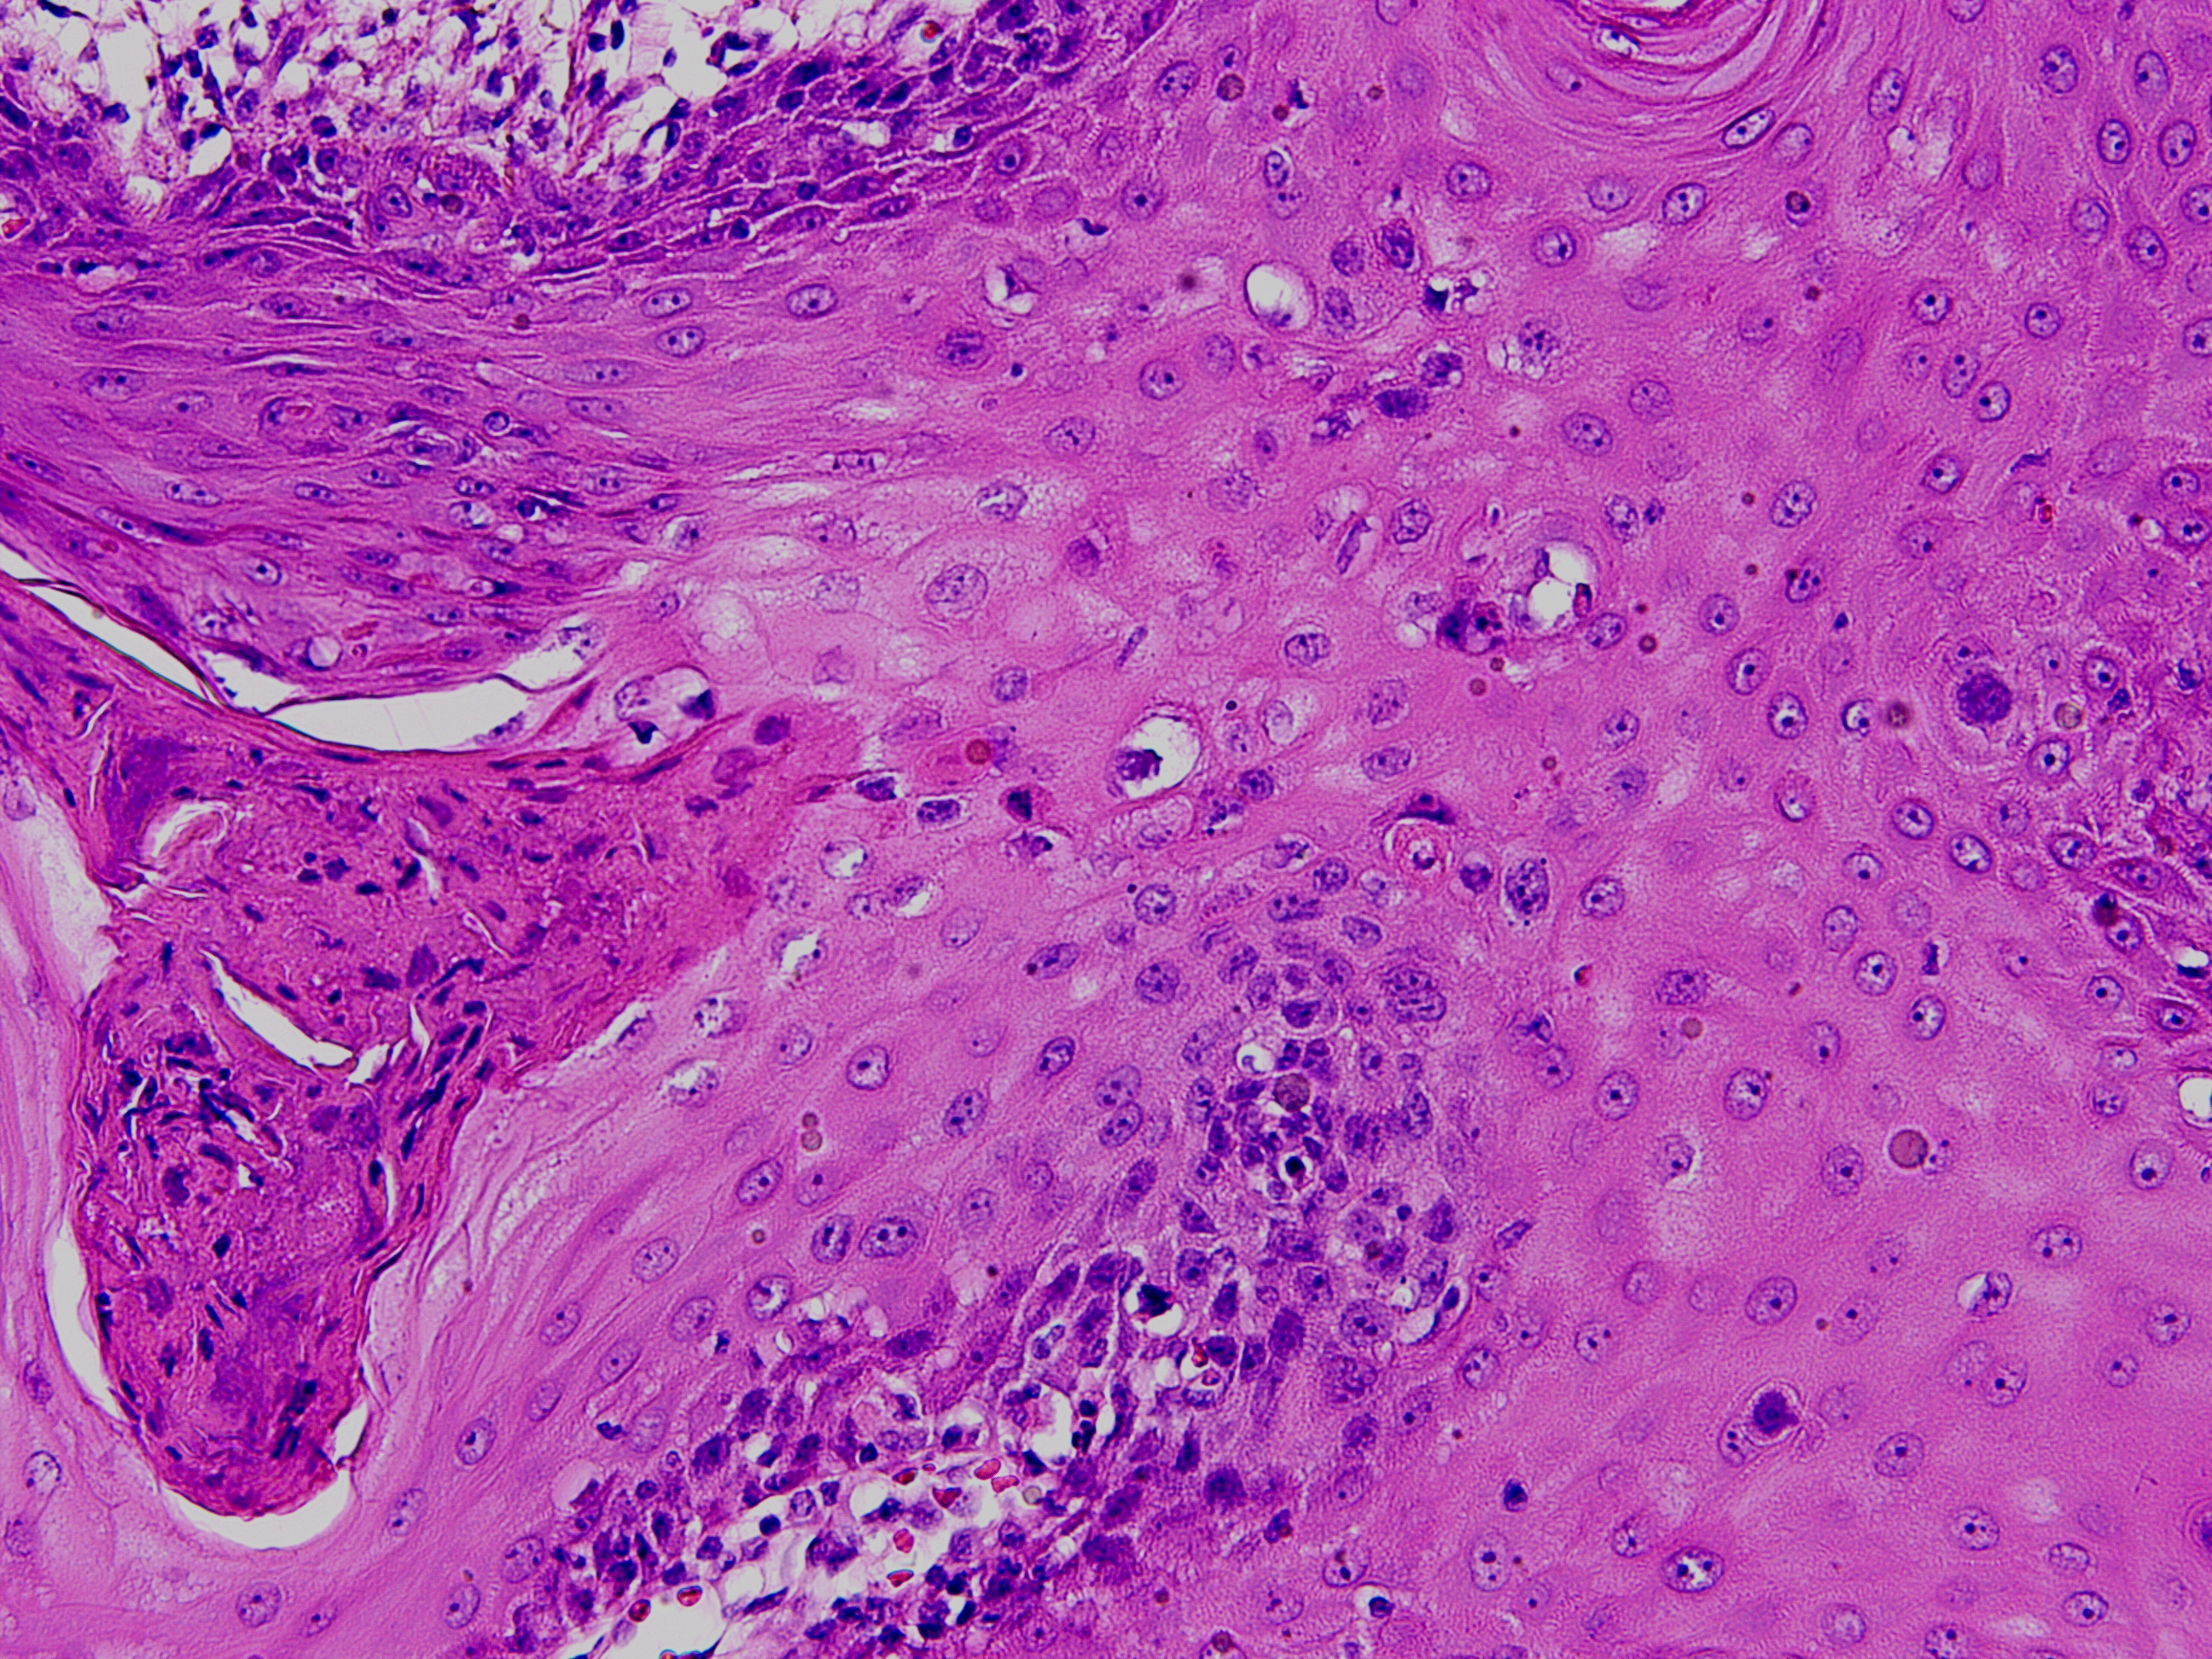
View 1: original magnification x200.
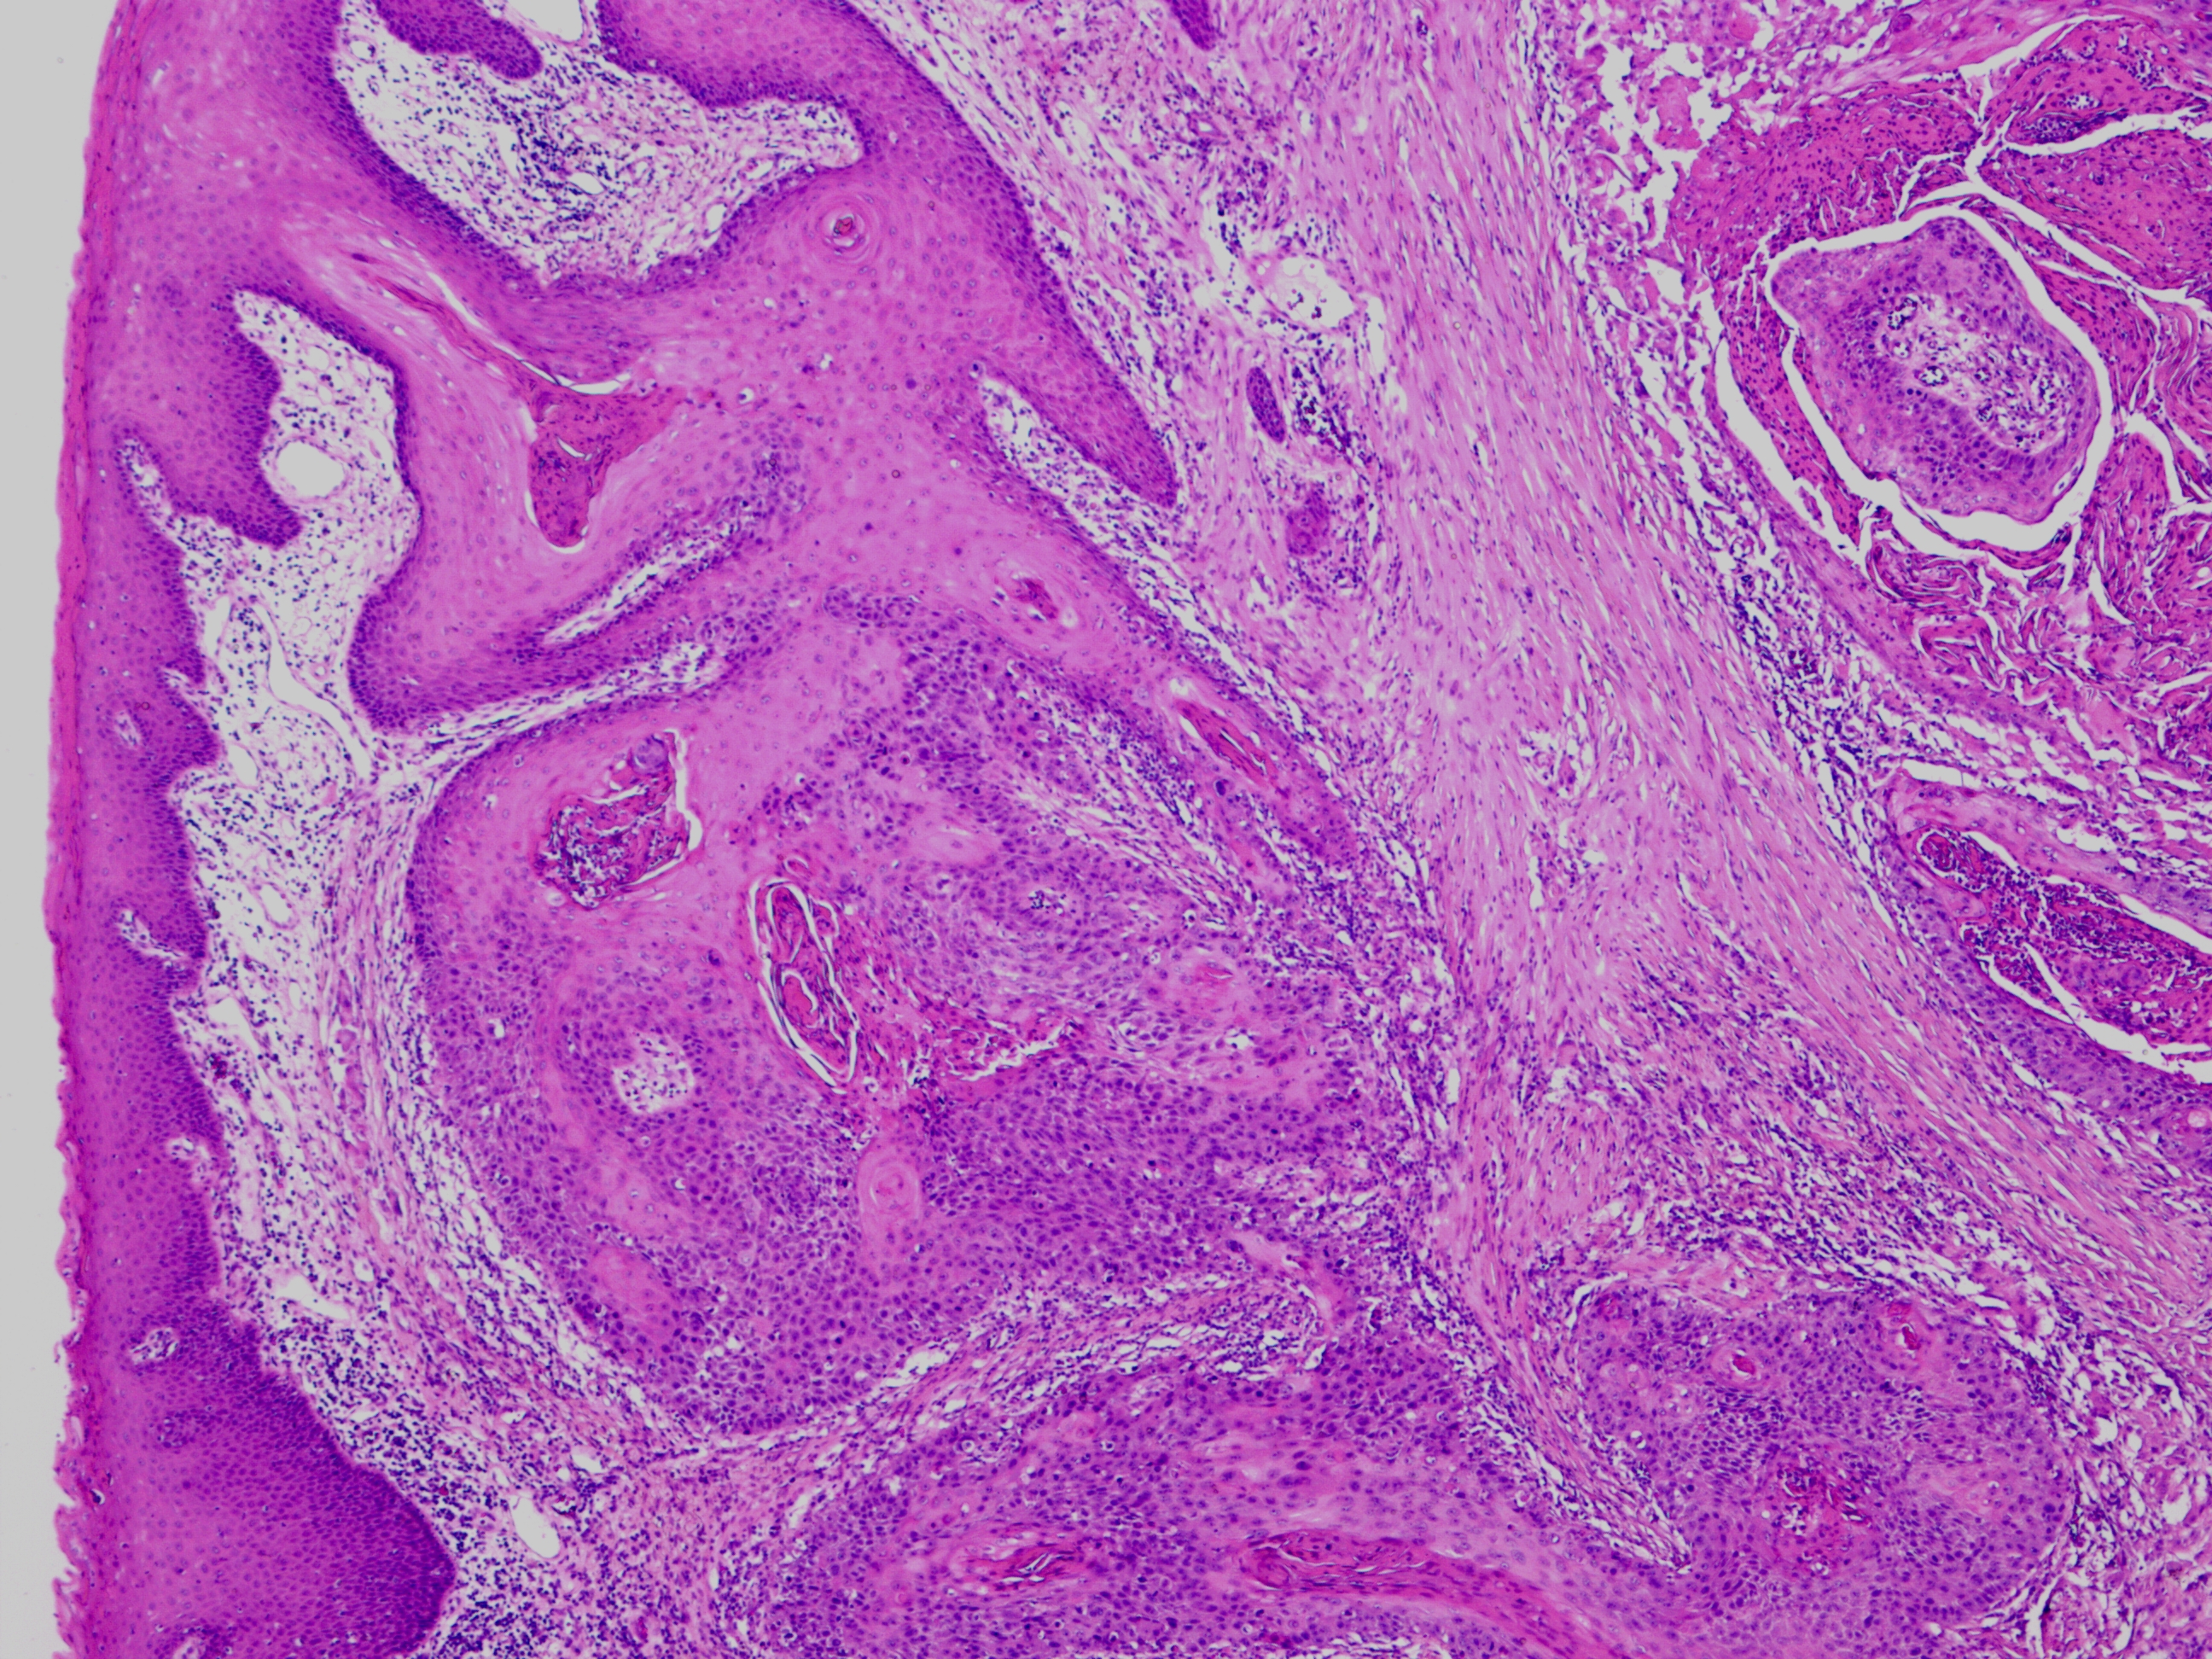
View 2: original magnification x40.
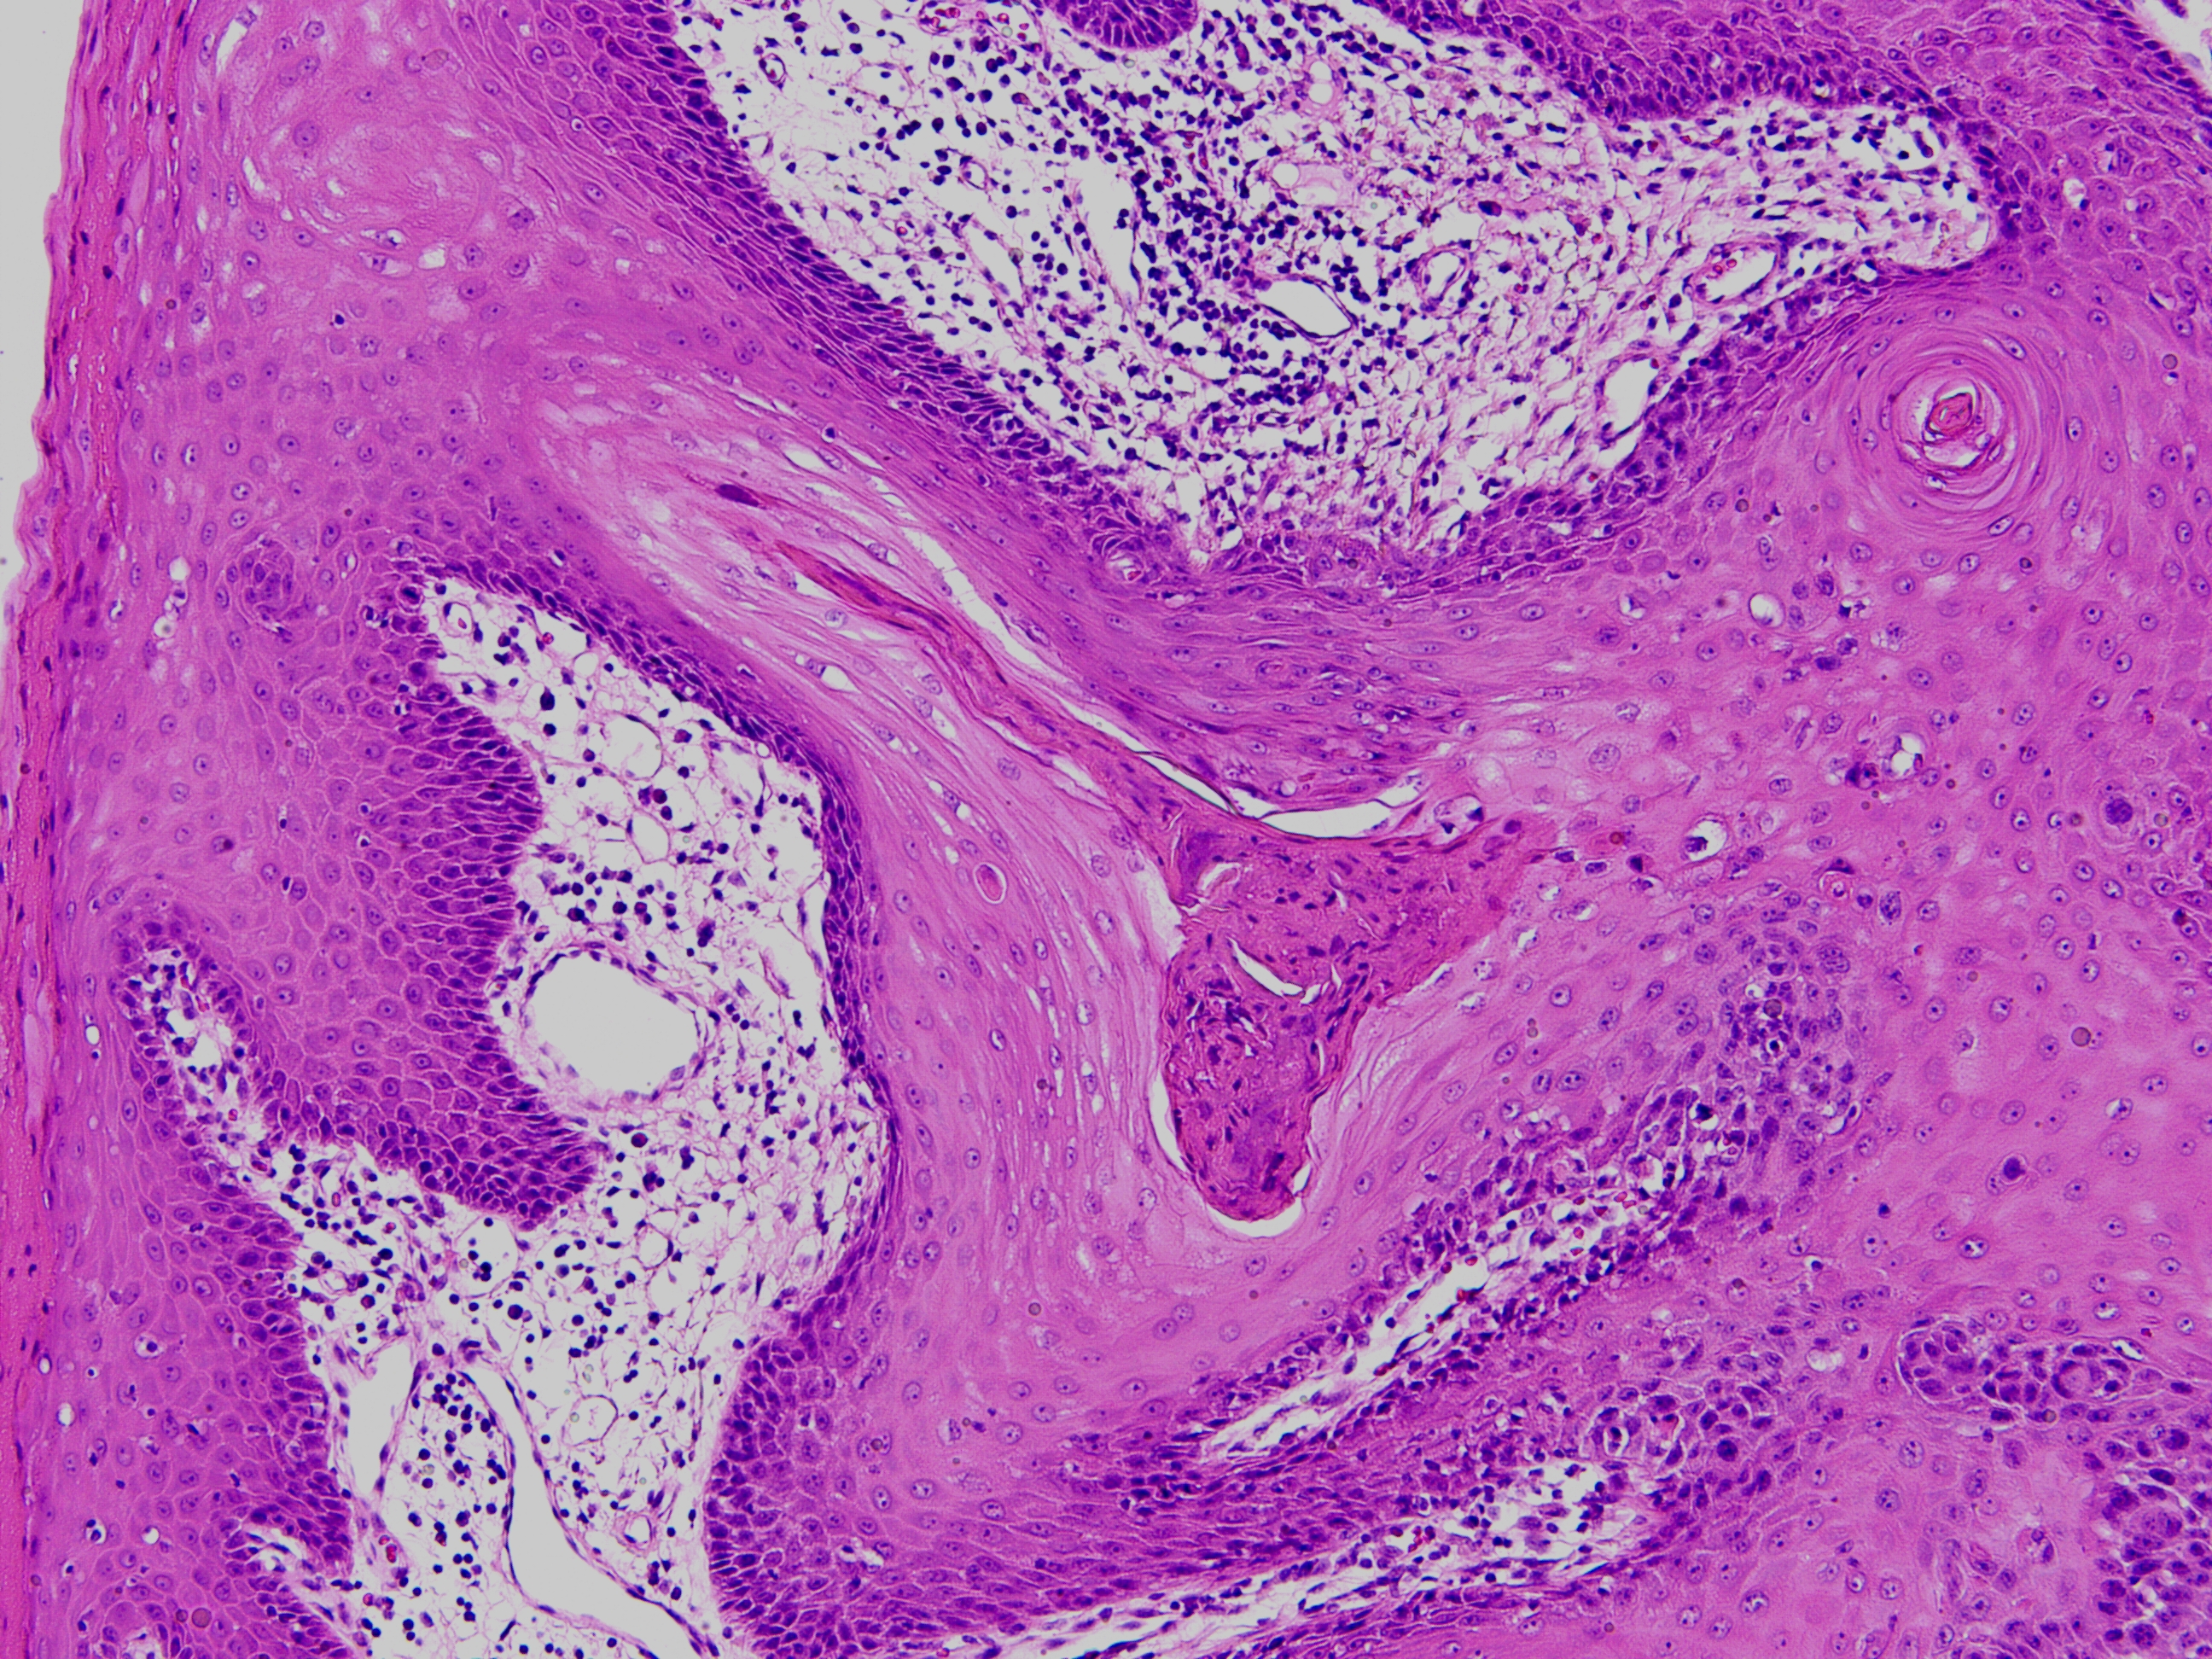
View 3: original magnification x100.
Light microscopy, hematoxylin and eosin stain, tissue from the tongue. In view is the lesion.
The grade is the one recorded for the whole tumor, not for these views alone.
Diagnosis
Moderately differentiated squamous cell carcinoma of the tongue.